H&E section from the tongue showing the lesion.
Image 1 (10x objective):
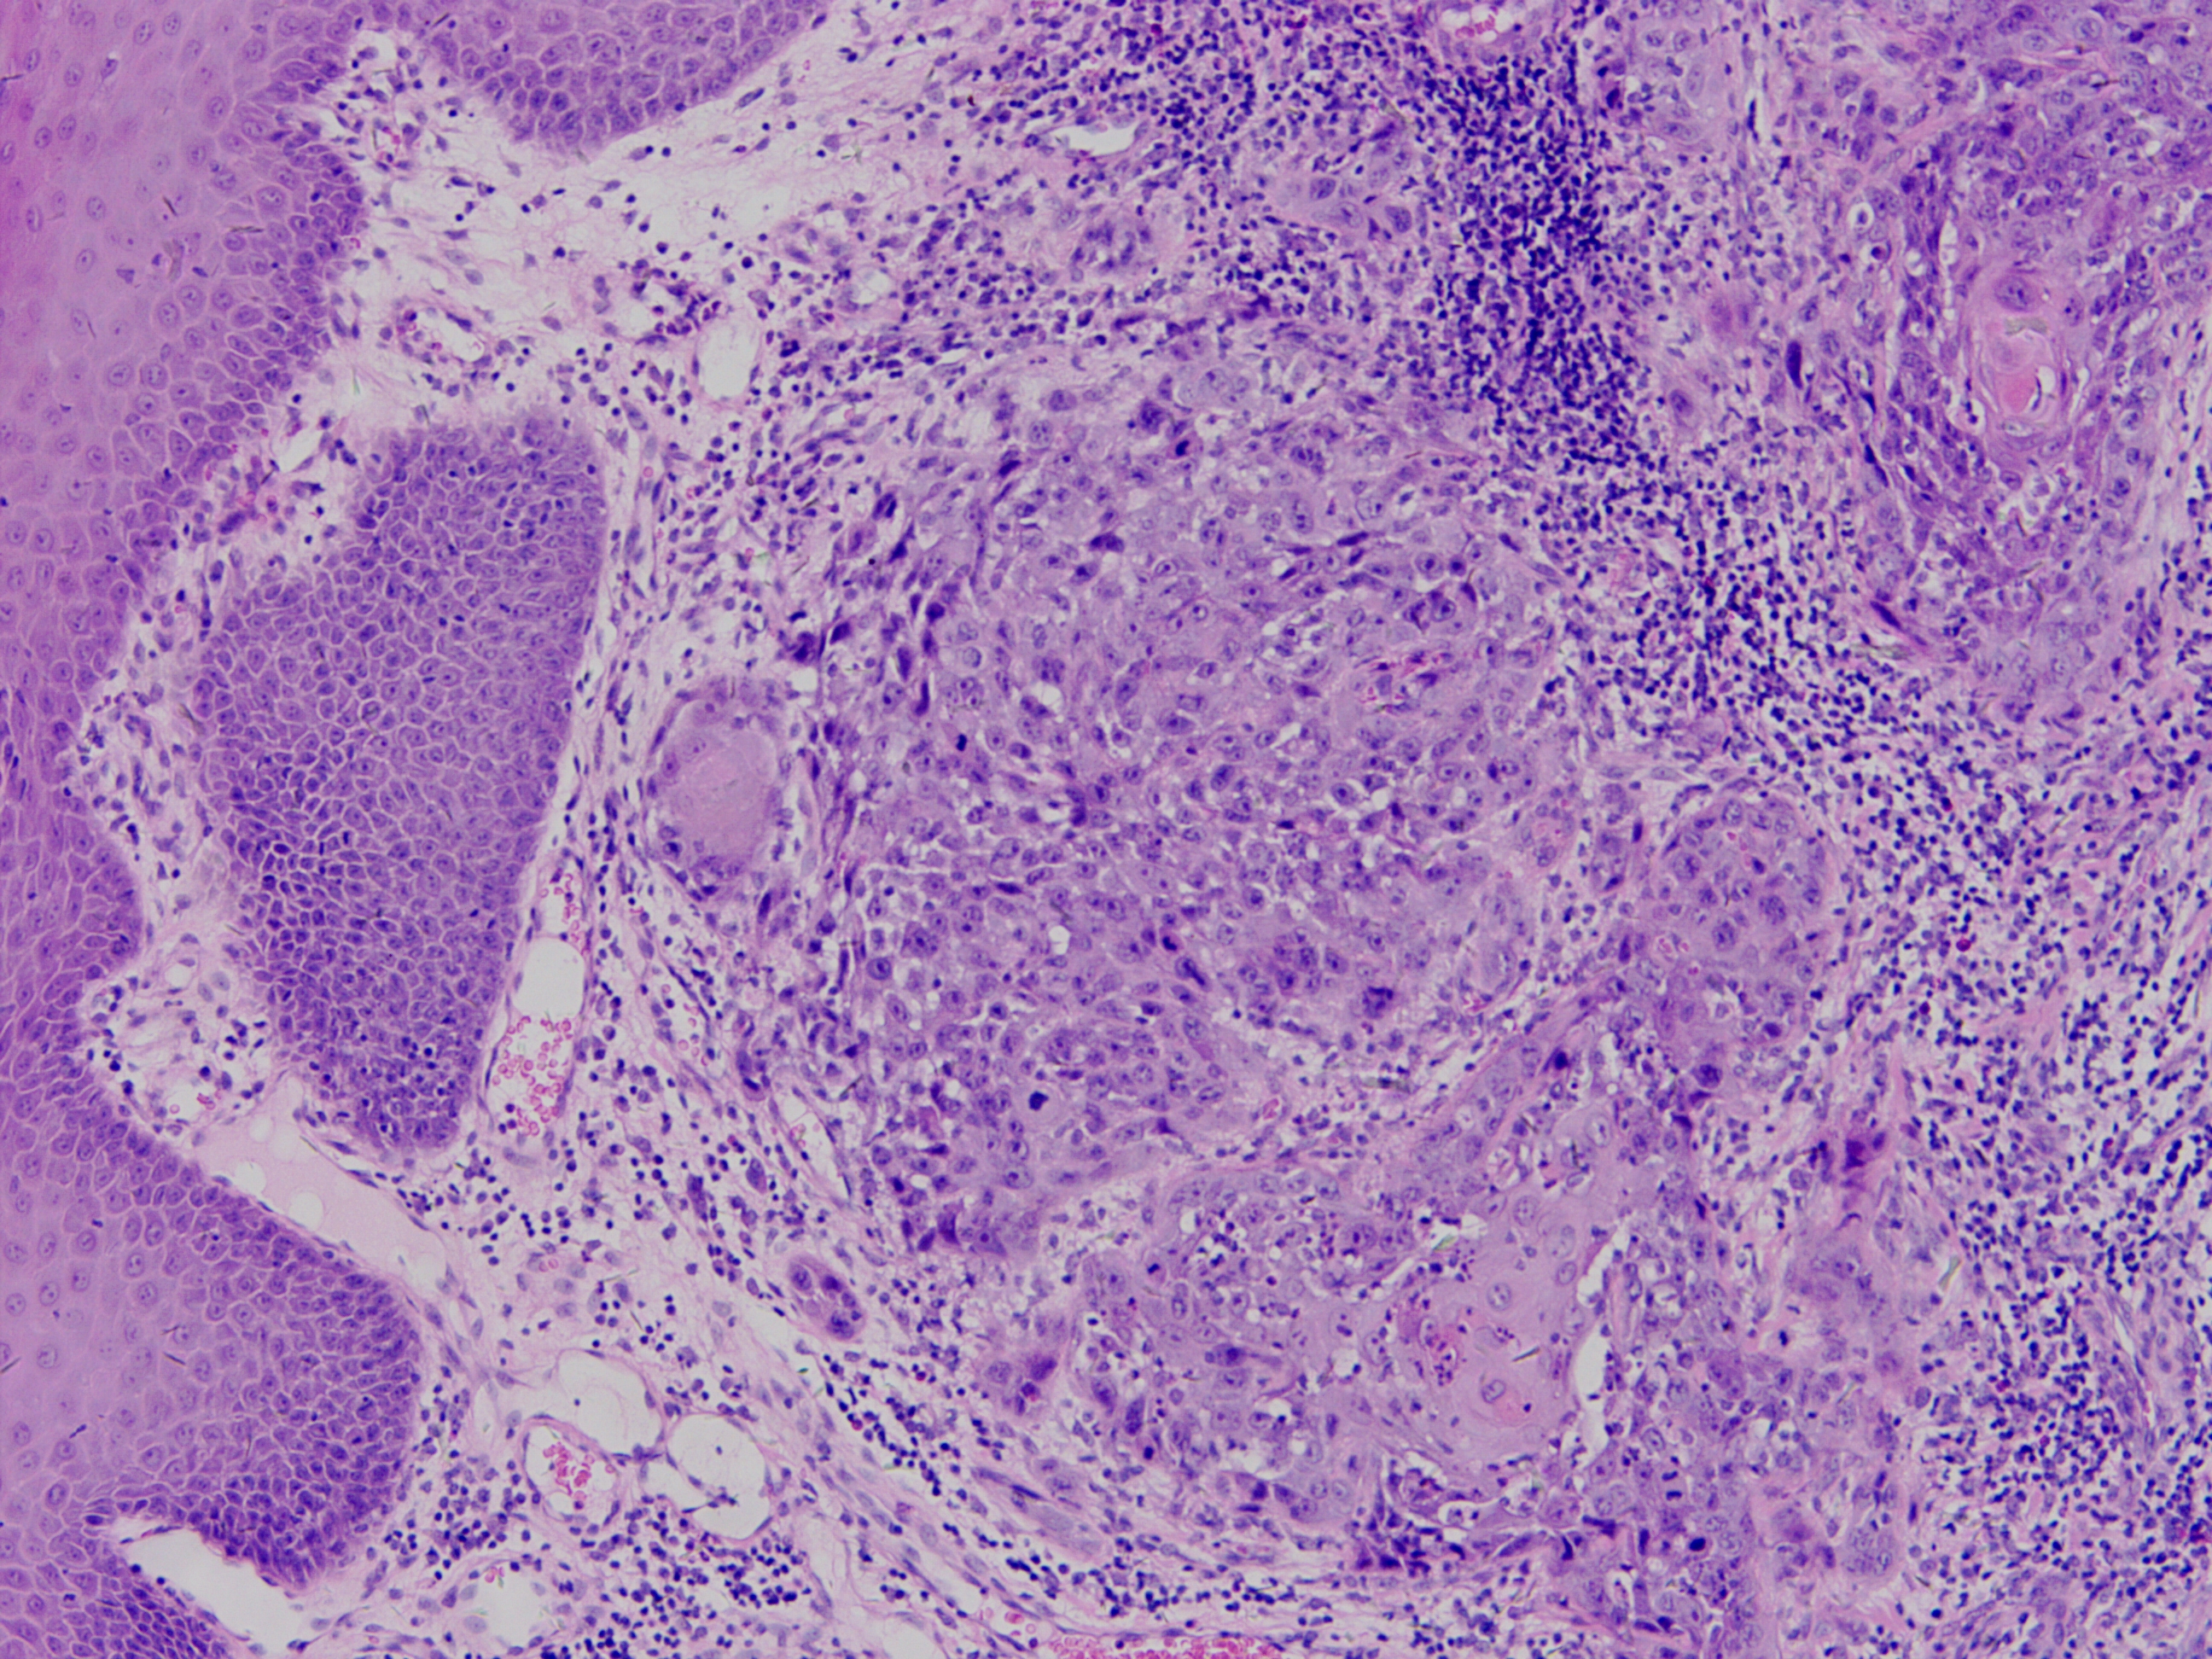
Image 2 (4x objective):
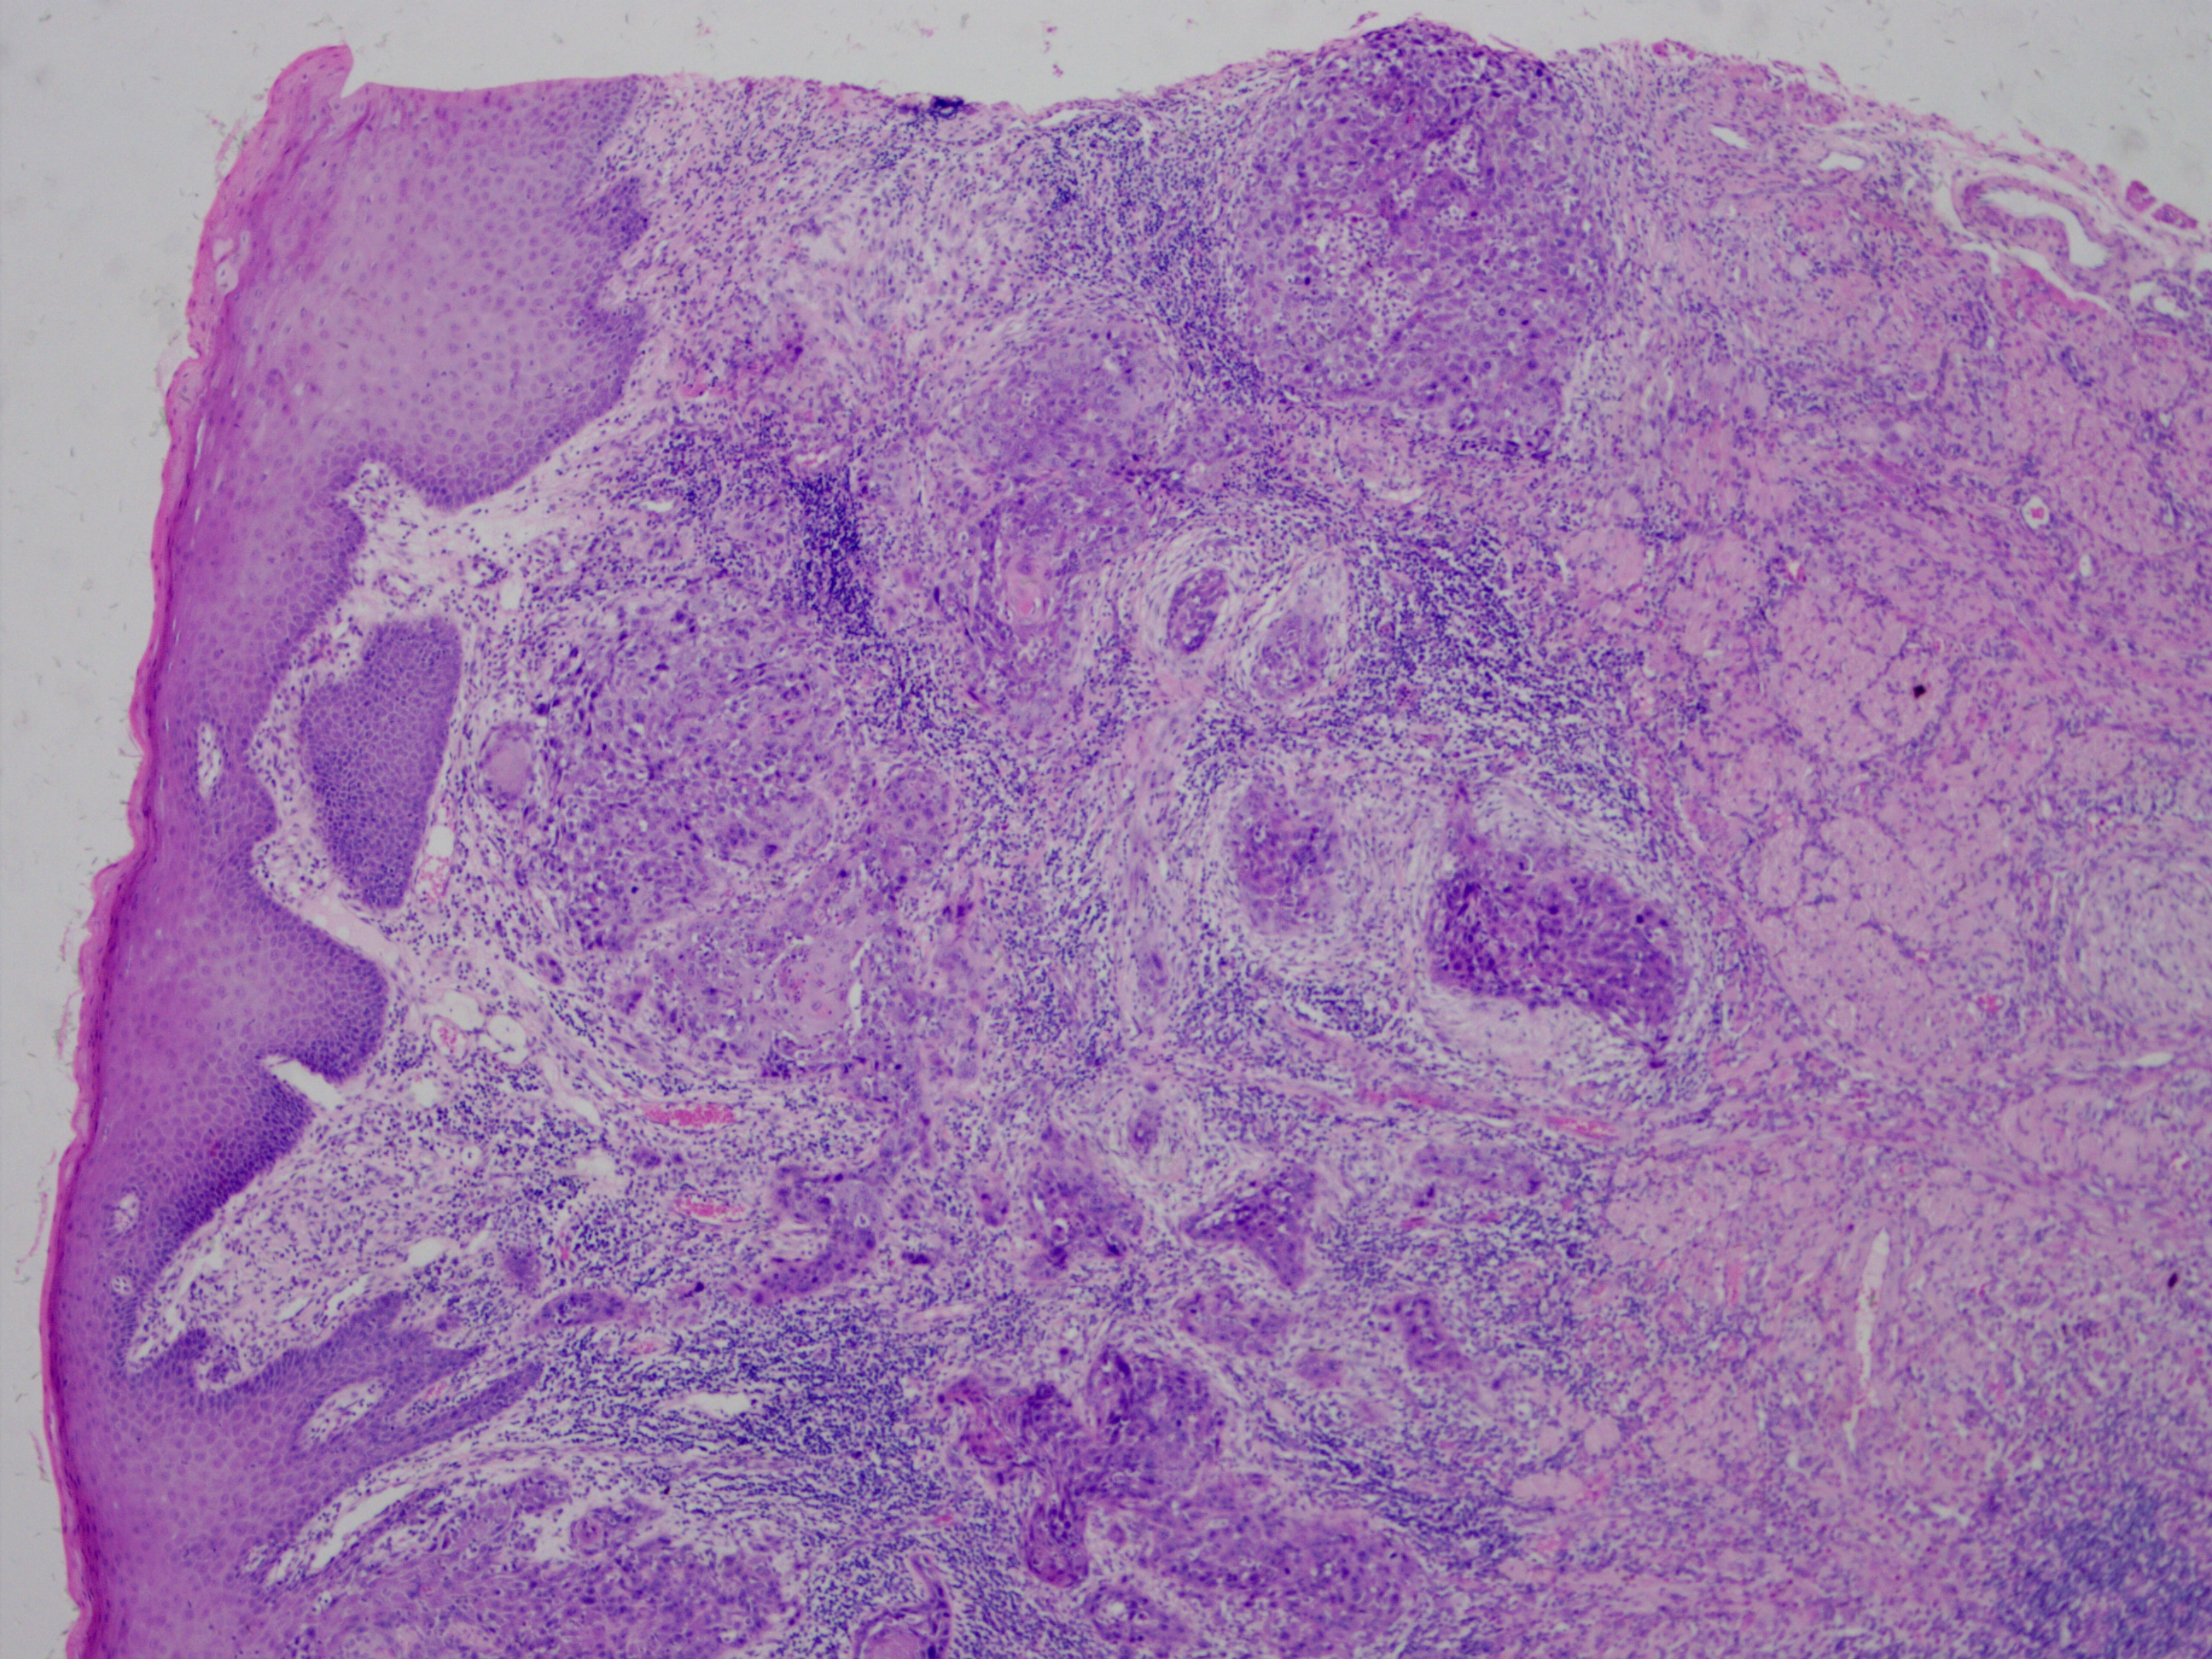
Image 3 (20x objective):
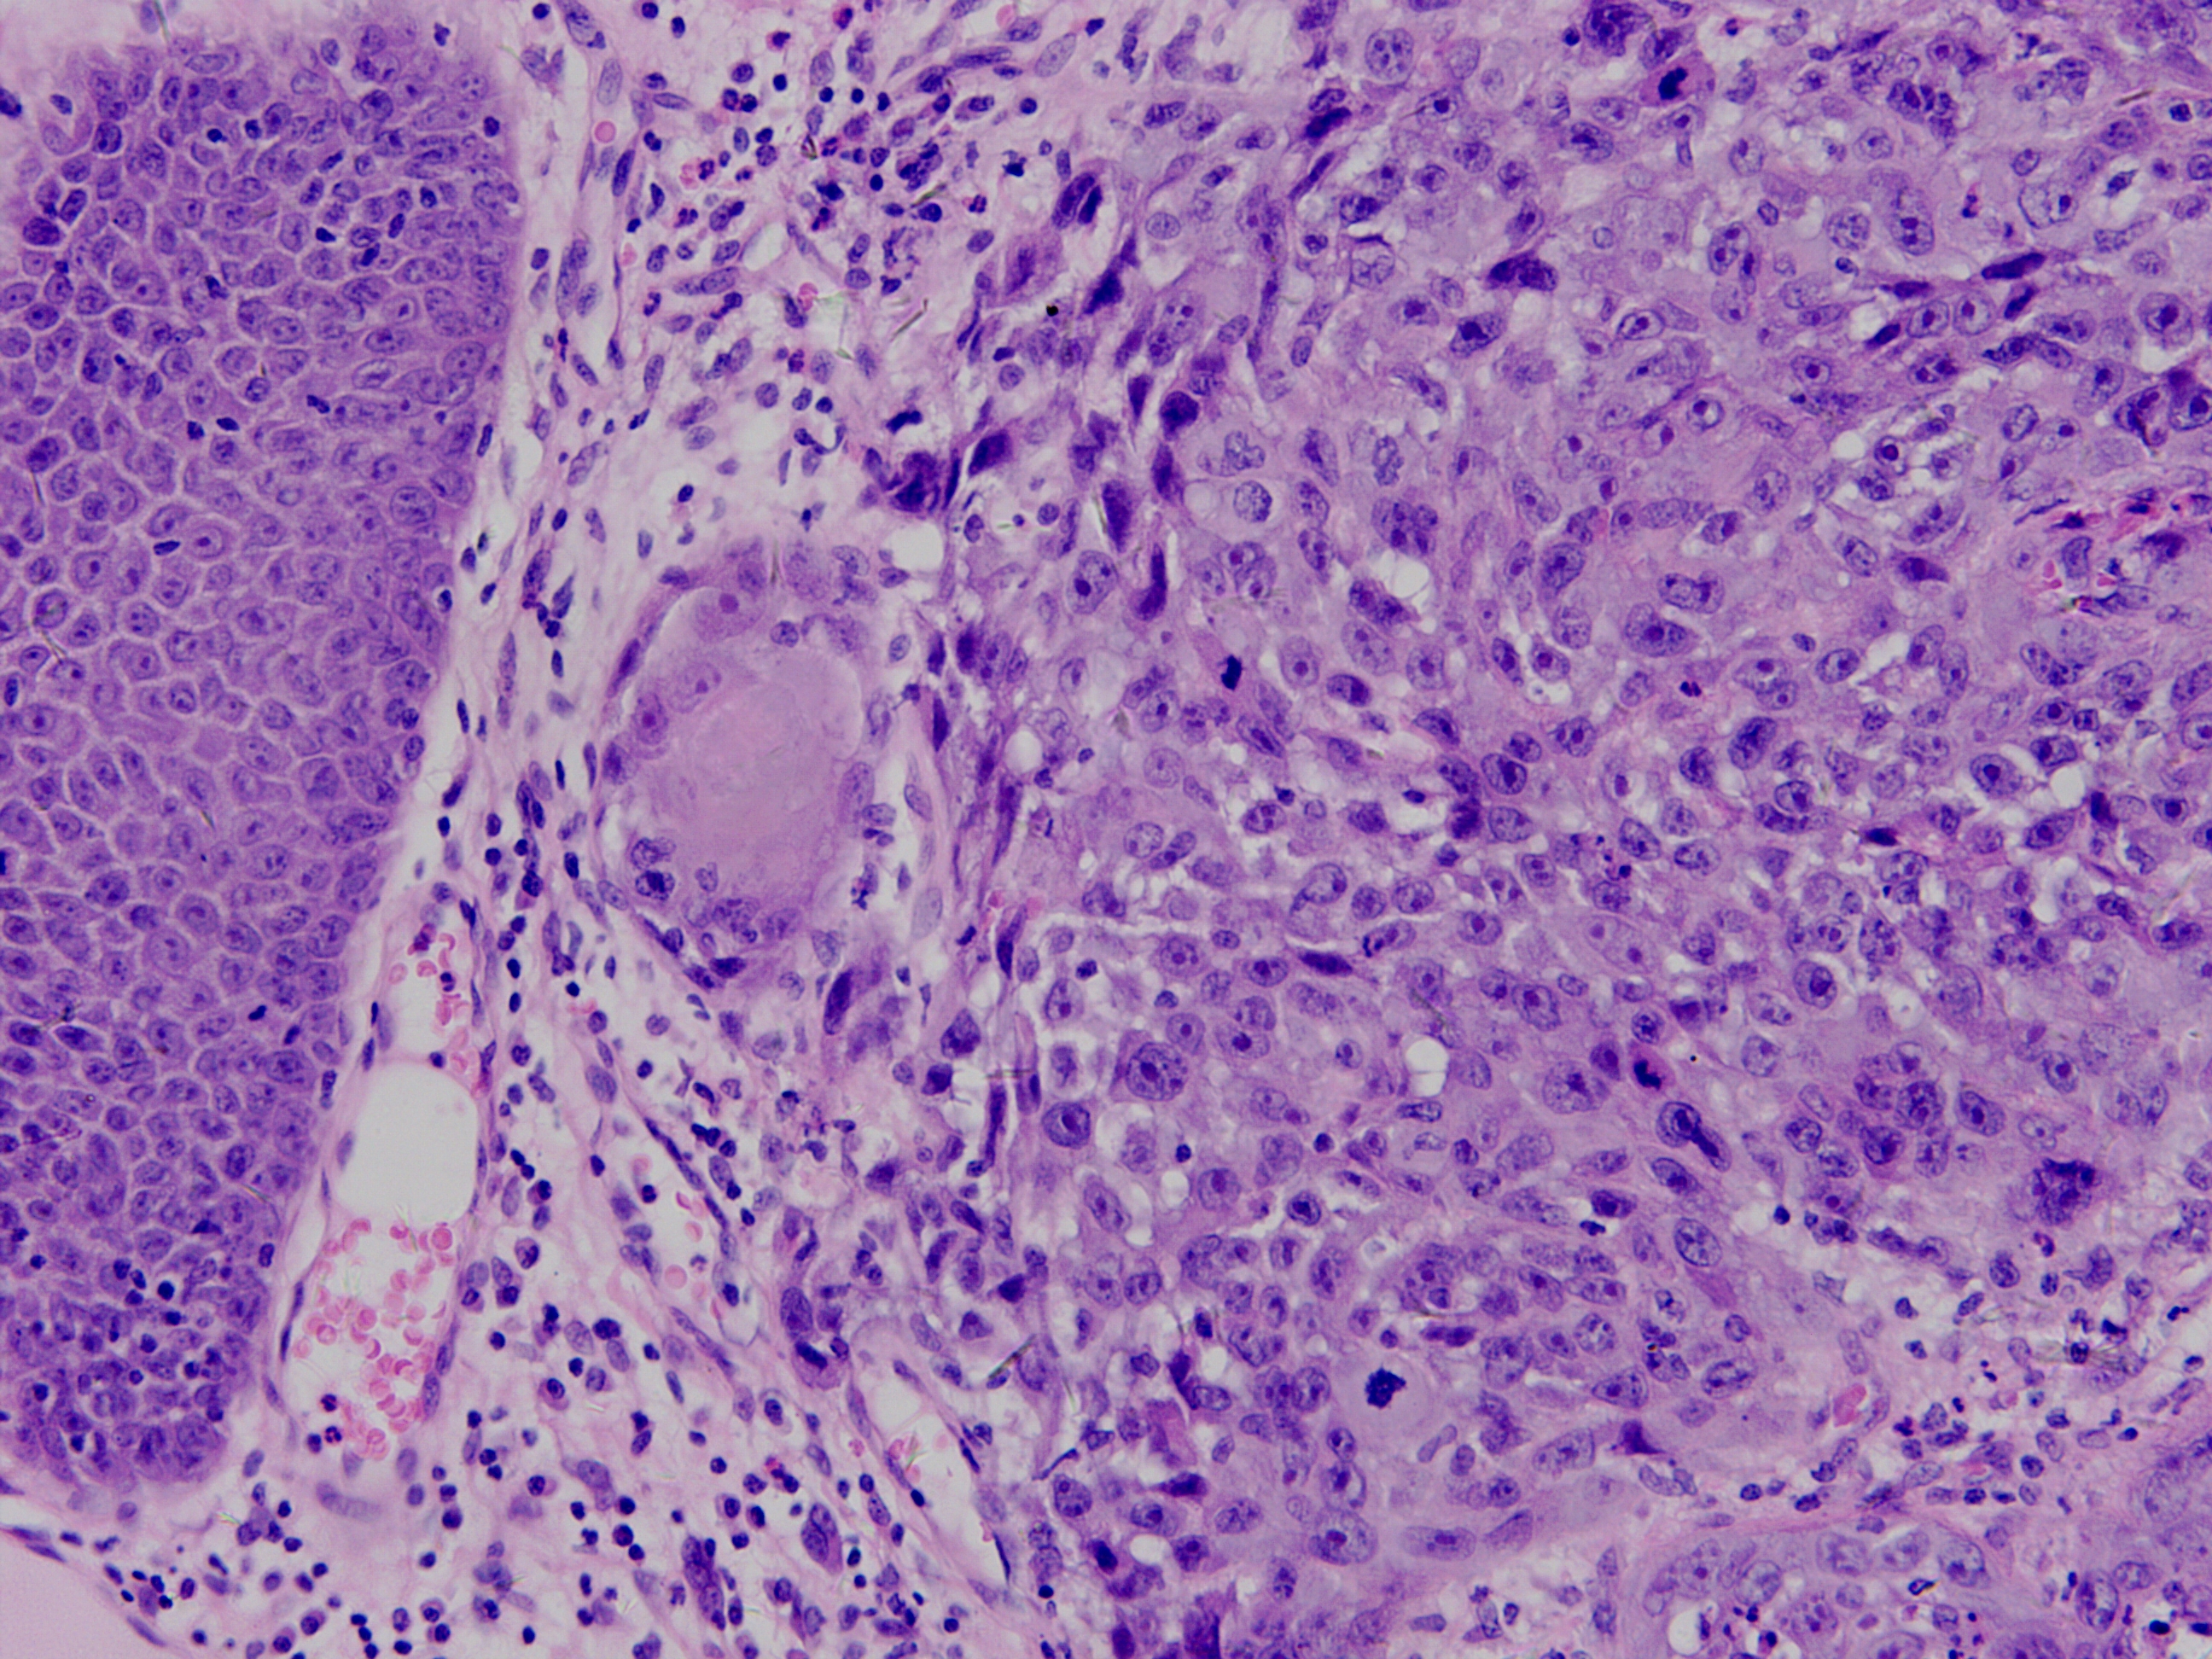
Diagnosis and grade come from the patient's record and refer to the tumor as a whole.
The tumor was diagnosed as moderately differentiated squamous cell carcinoma (G2).